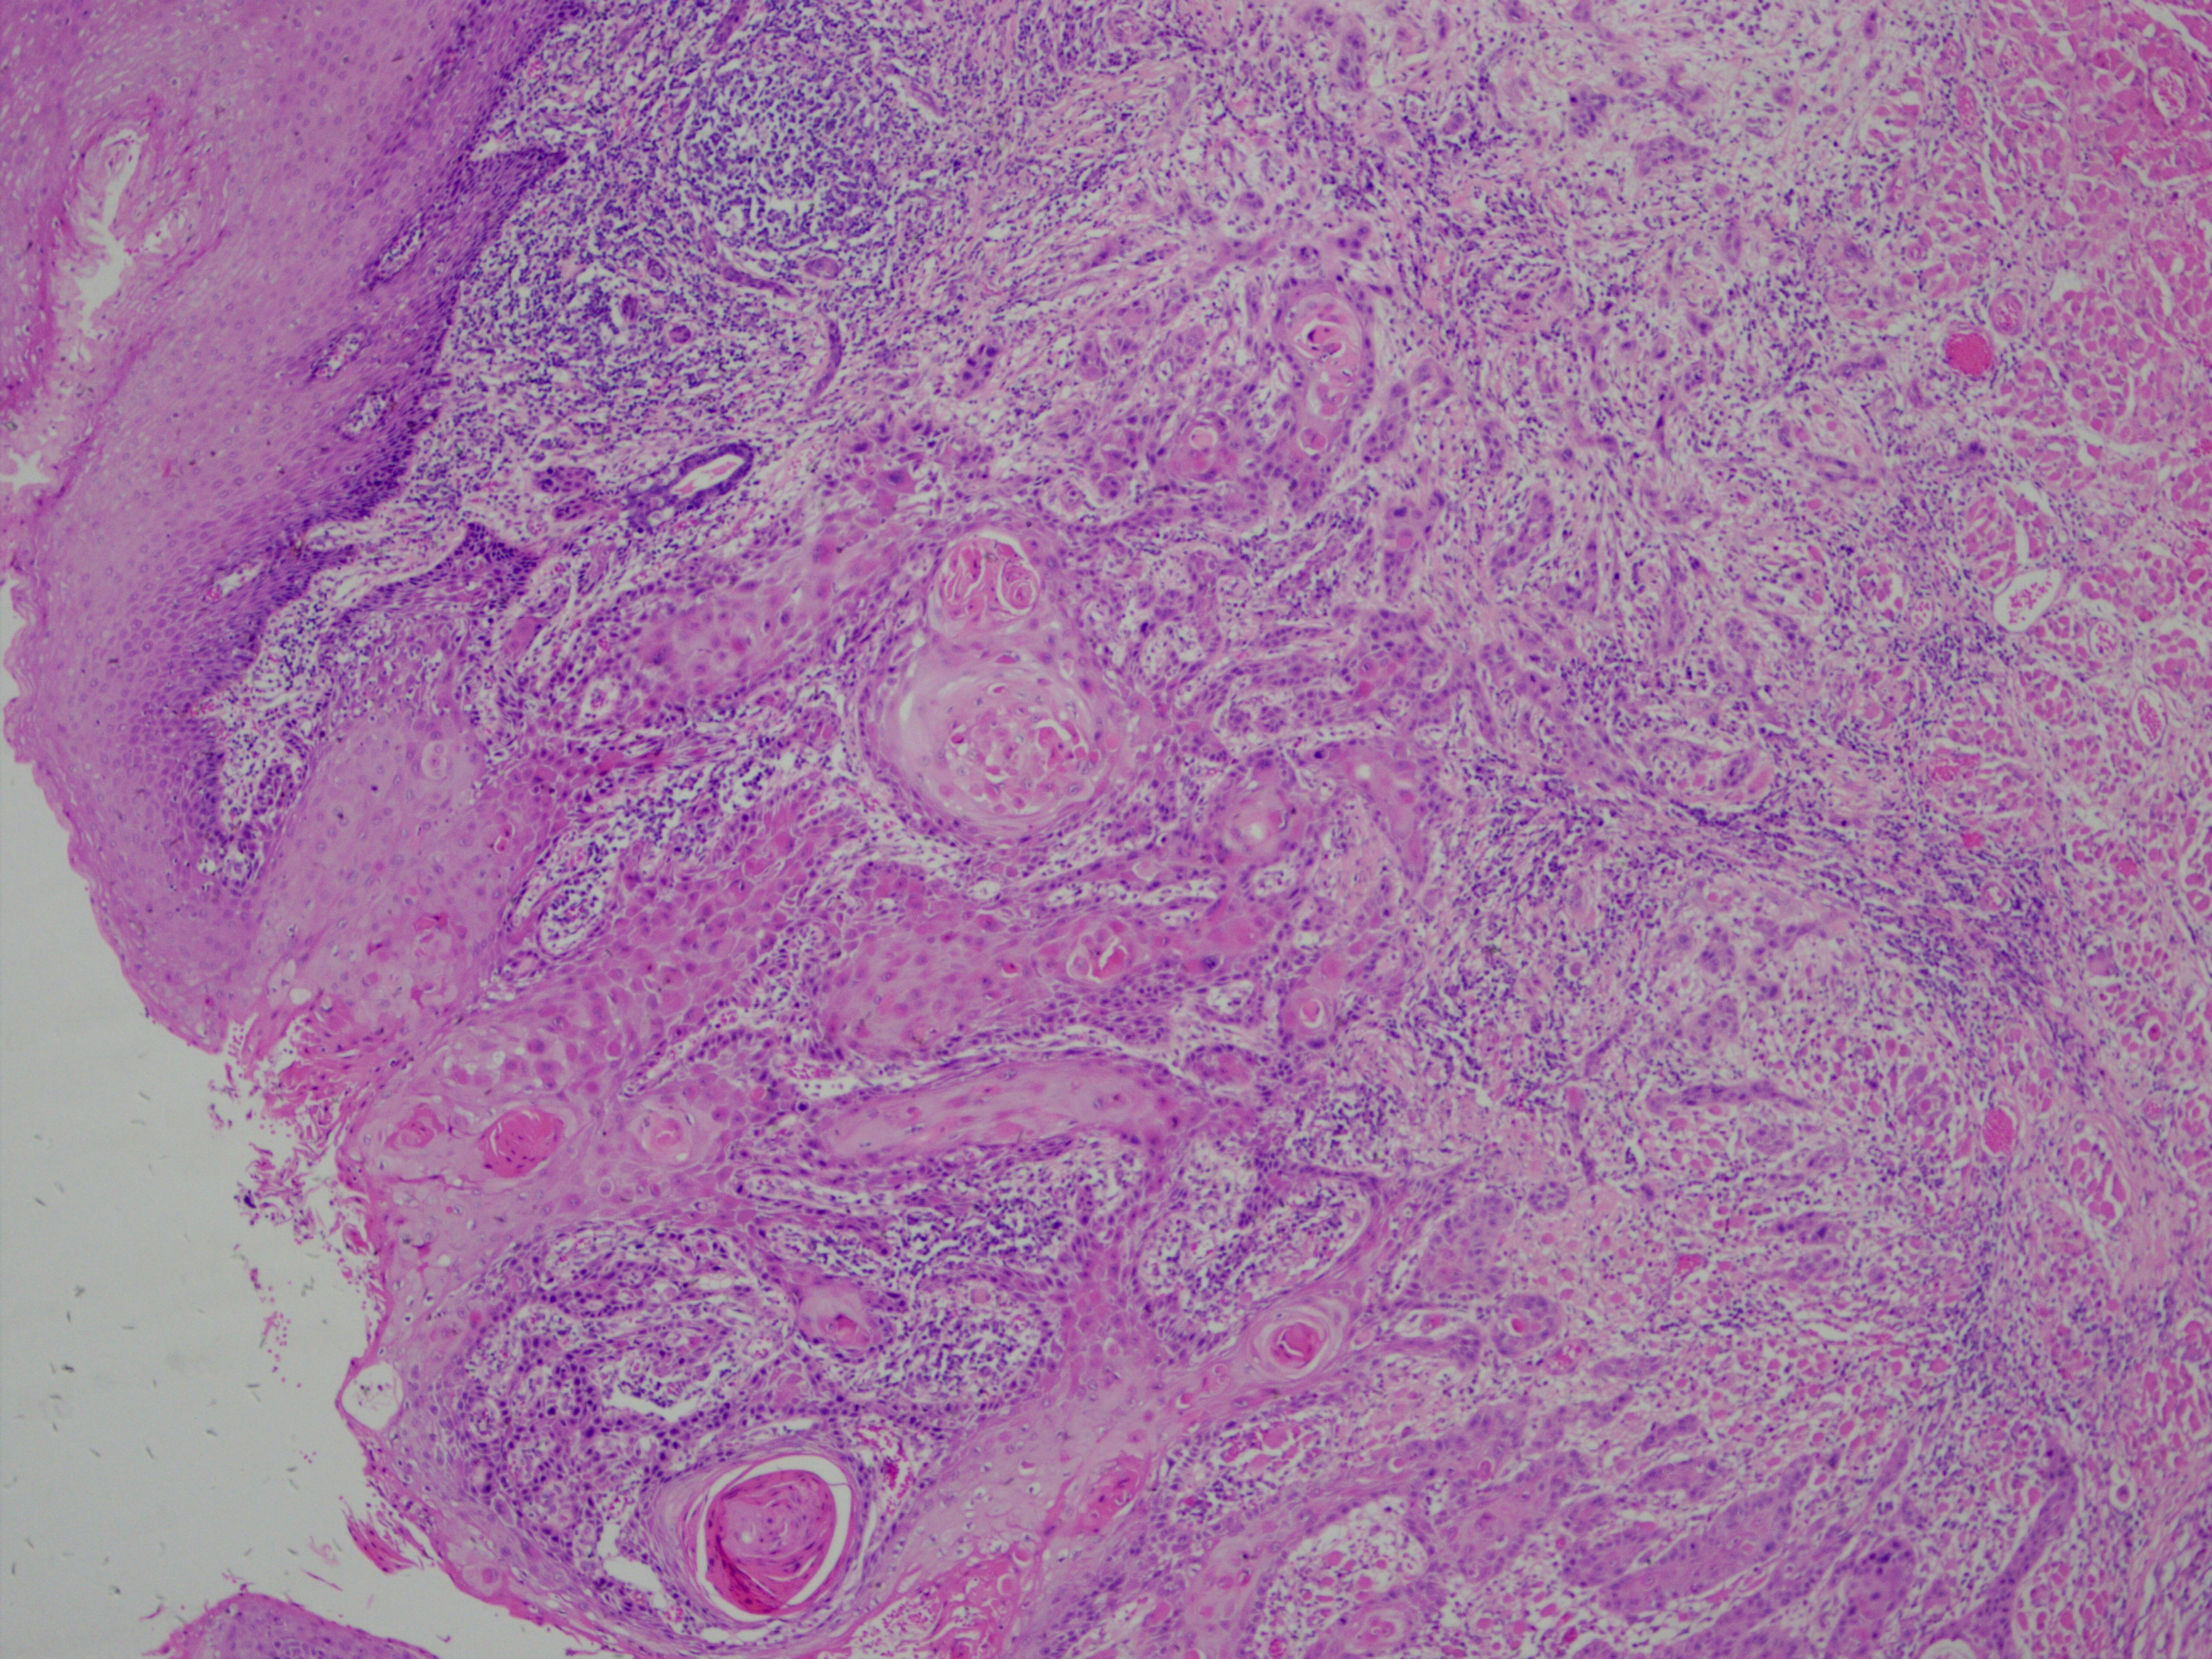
Figure 1. H&E, original magnification x40.
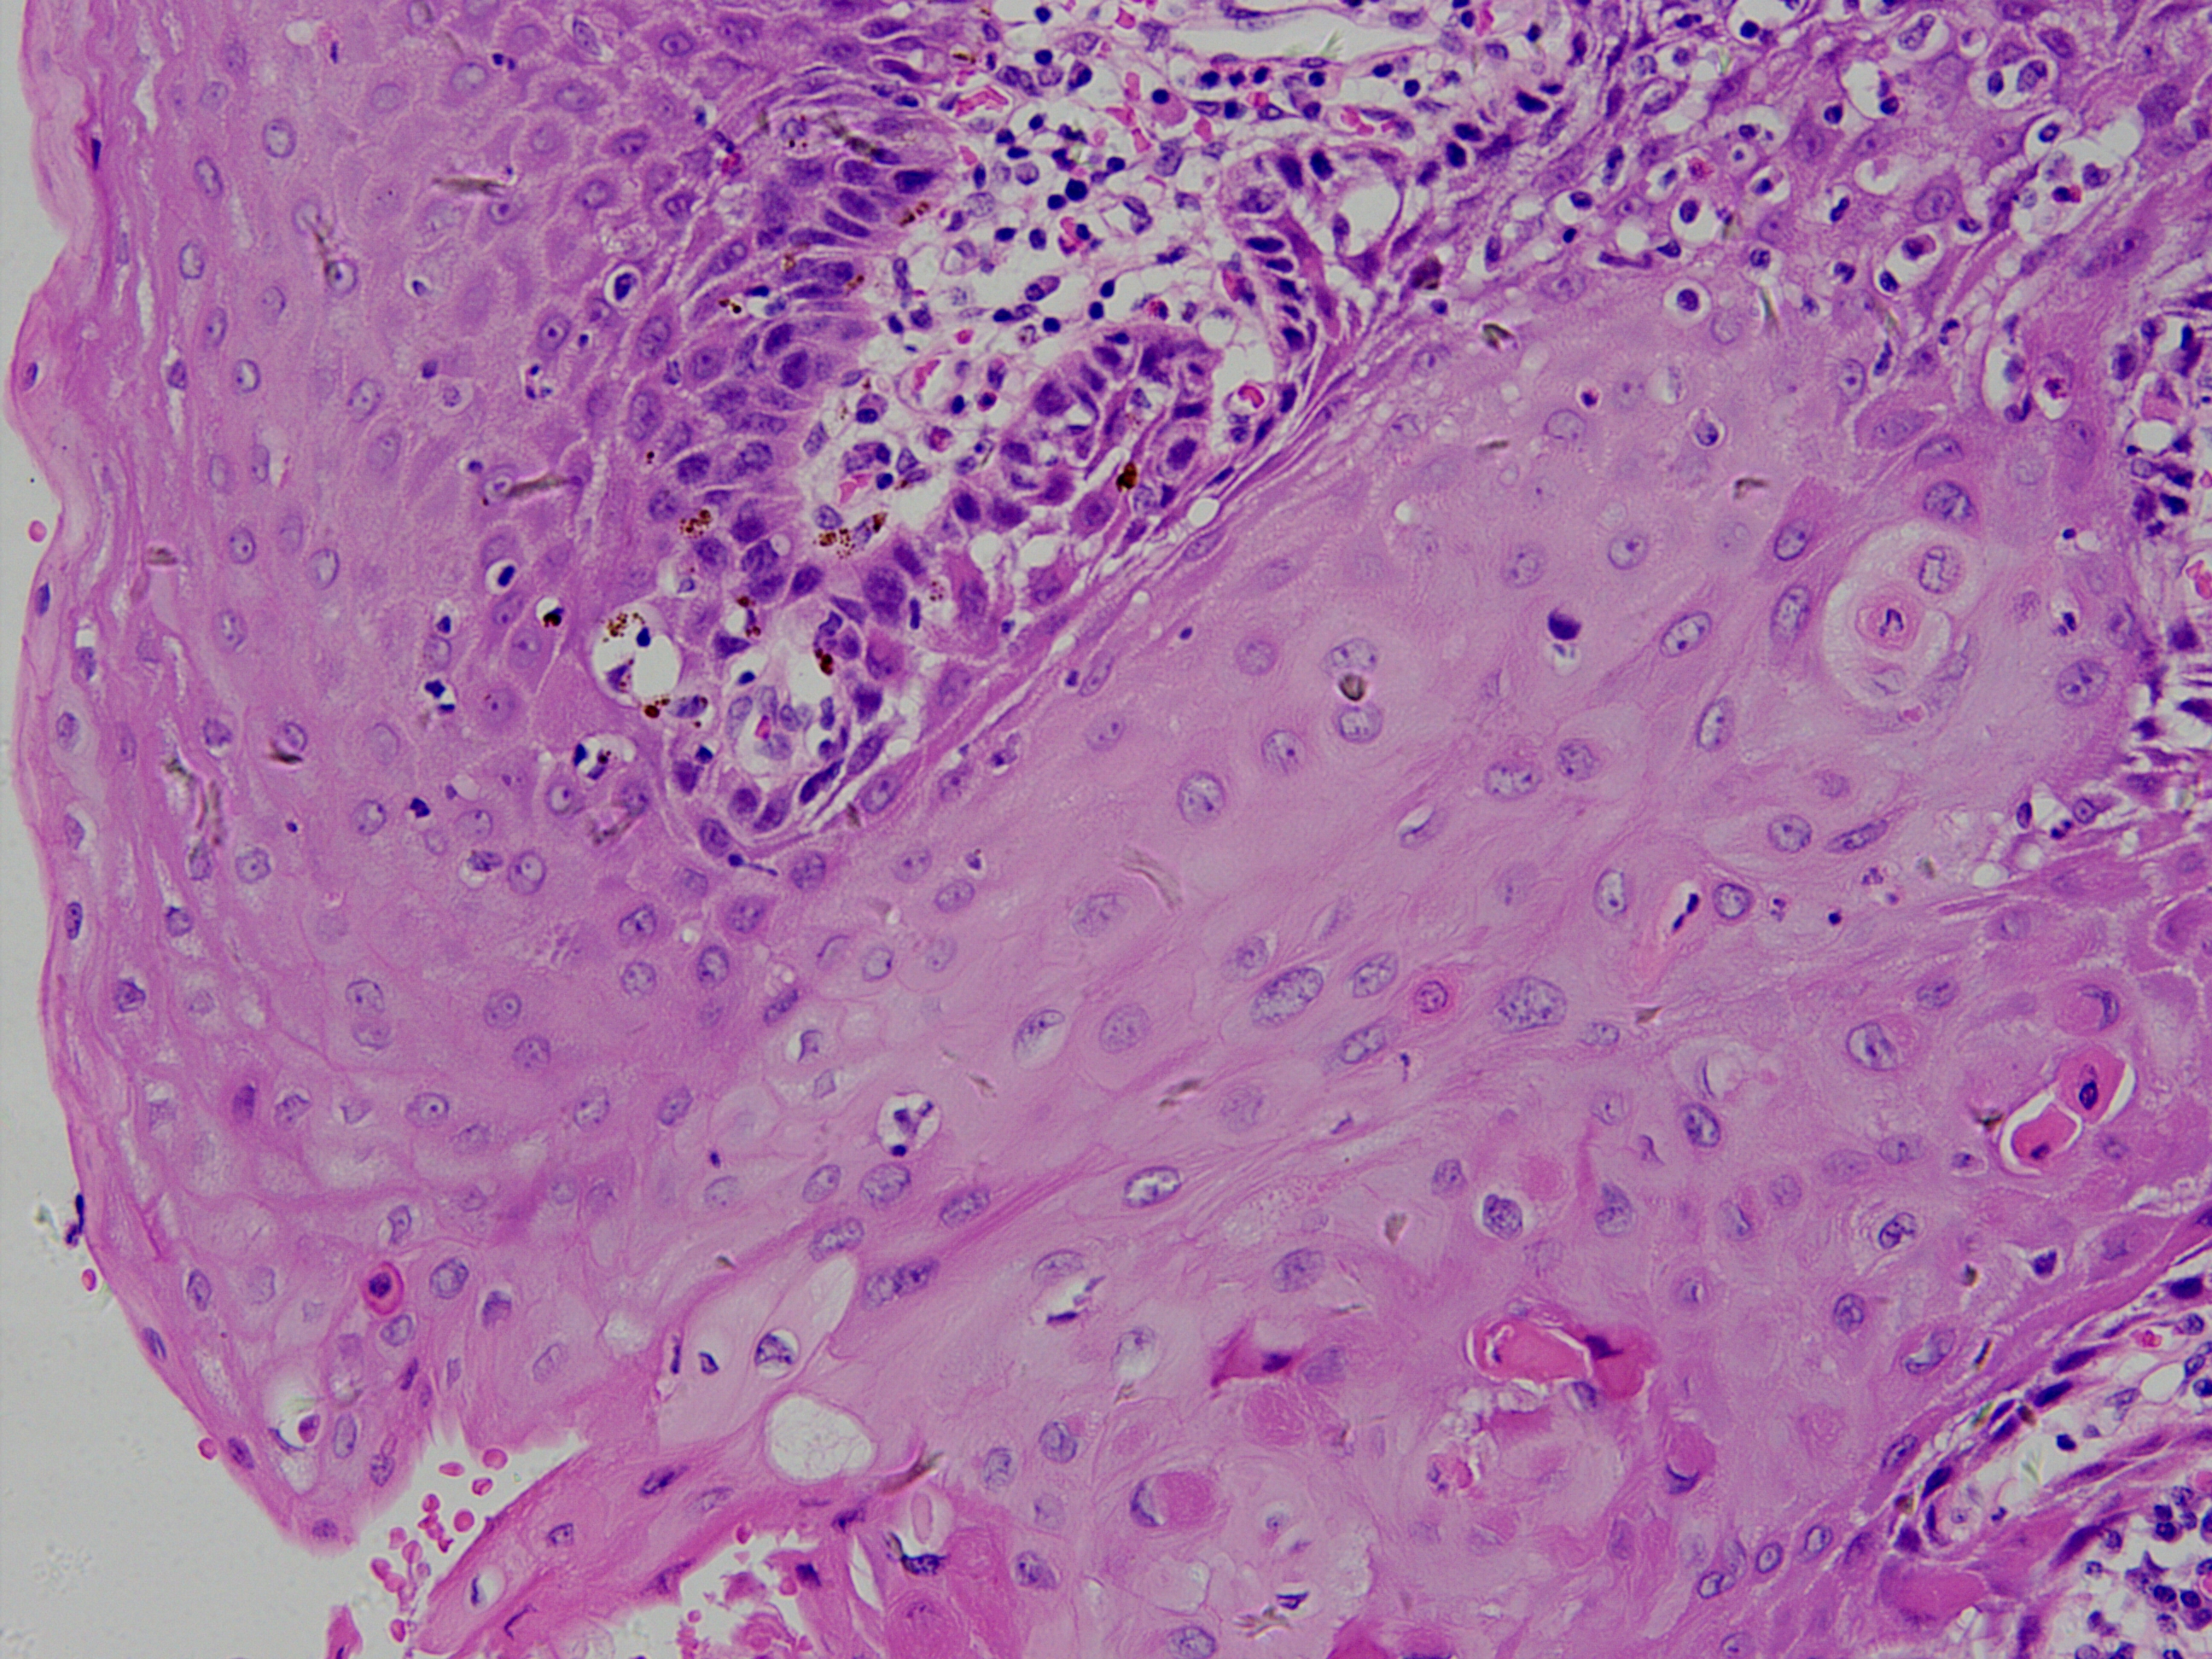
Figure 2. H&E, original magnification x200.
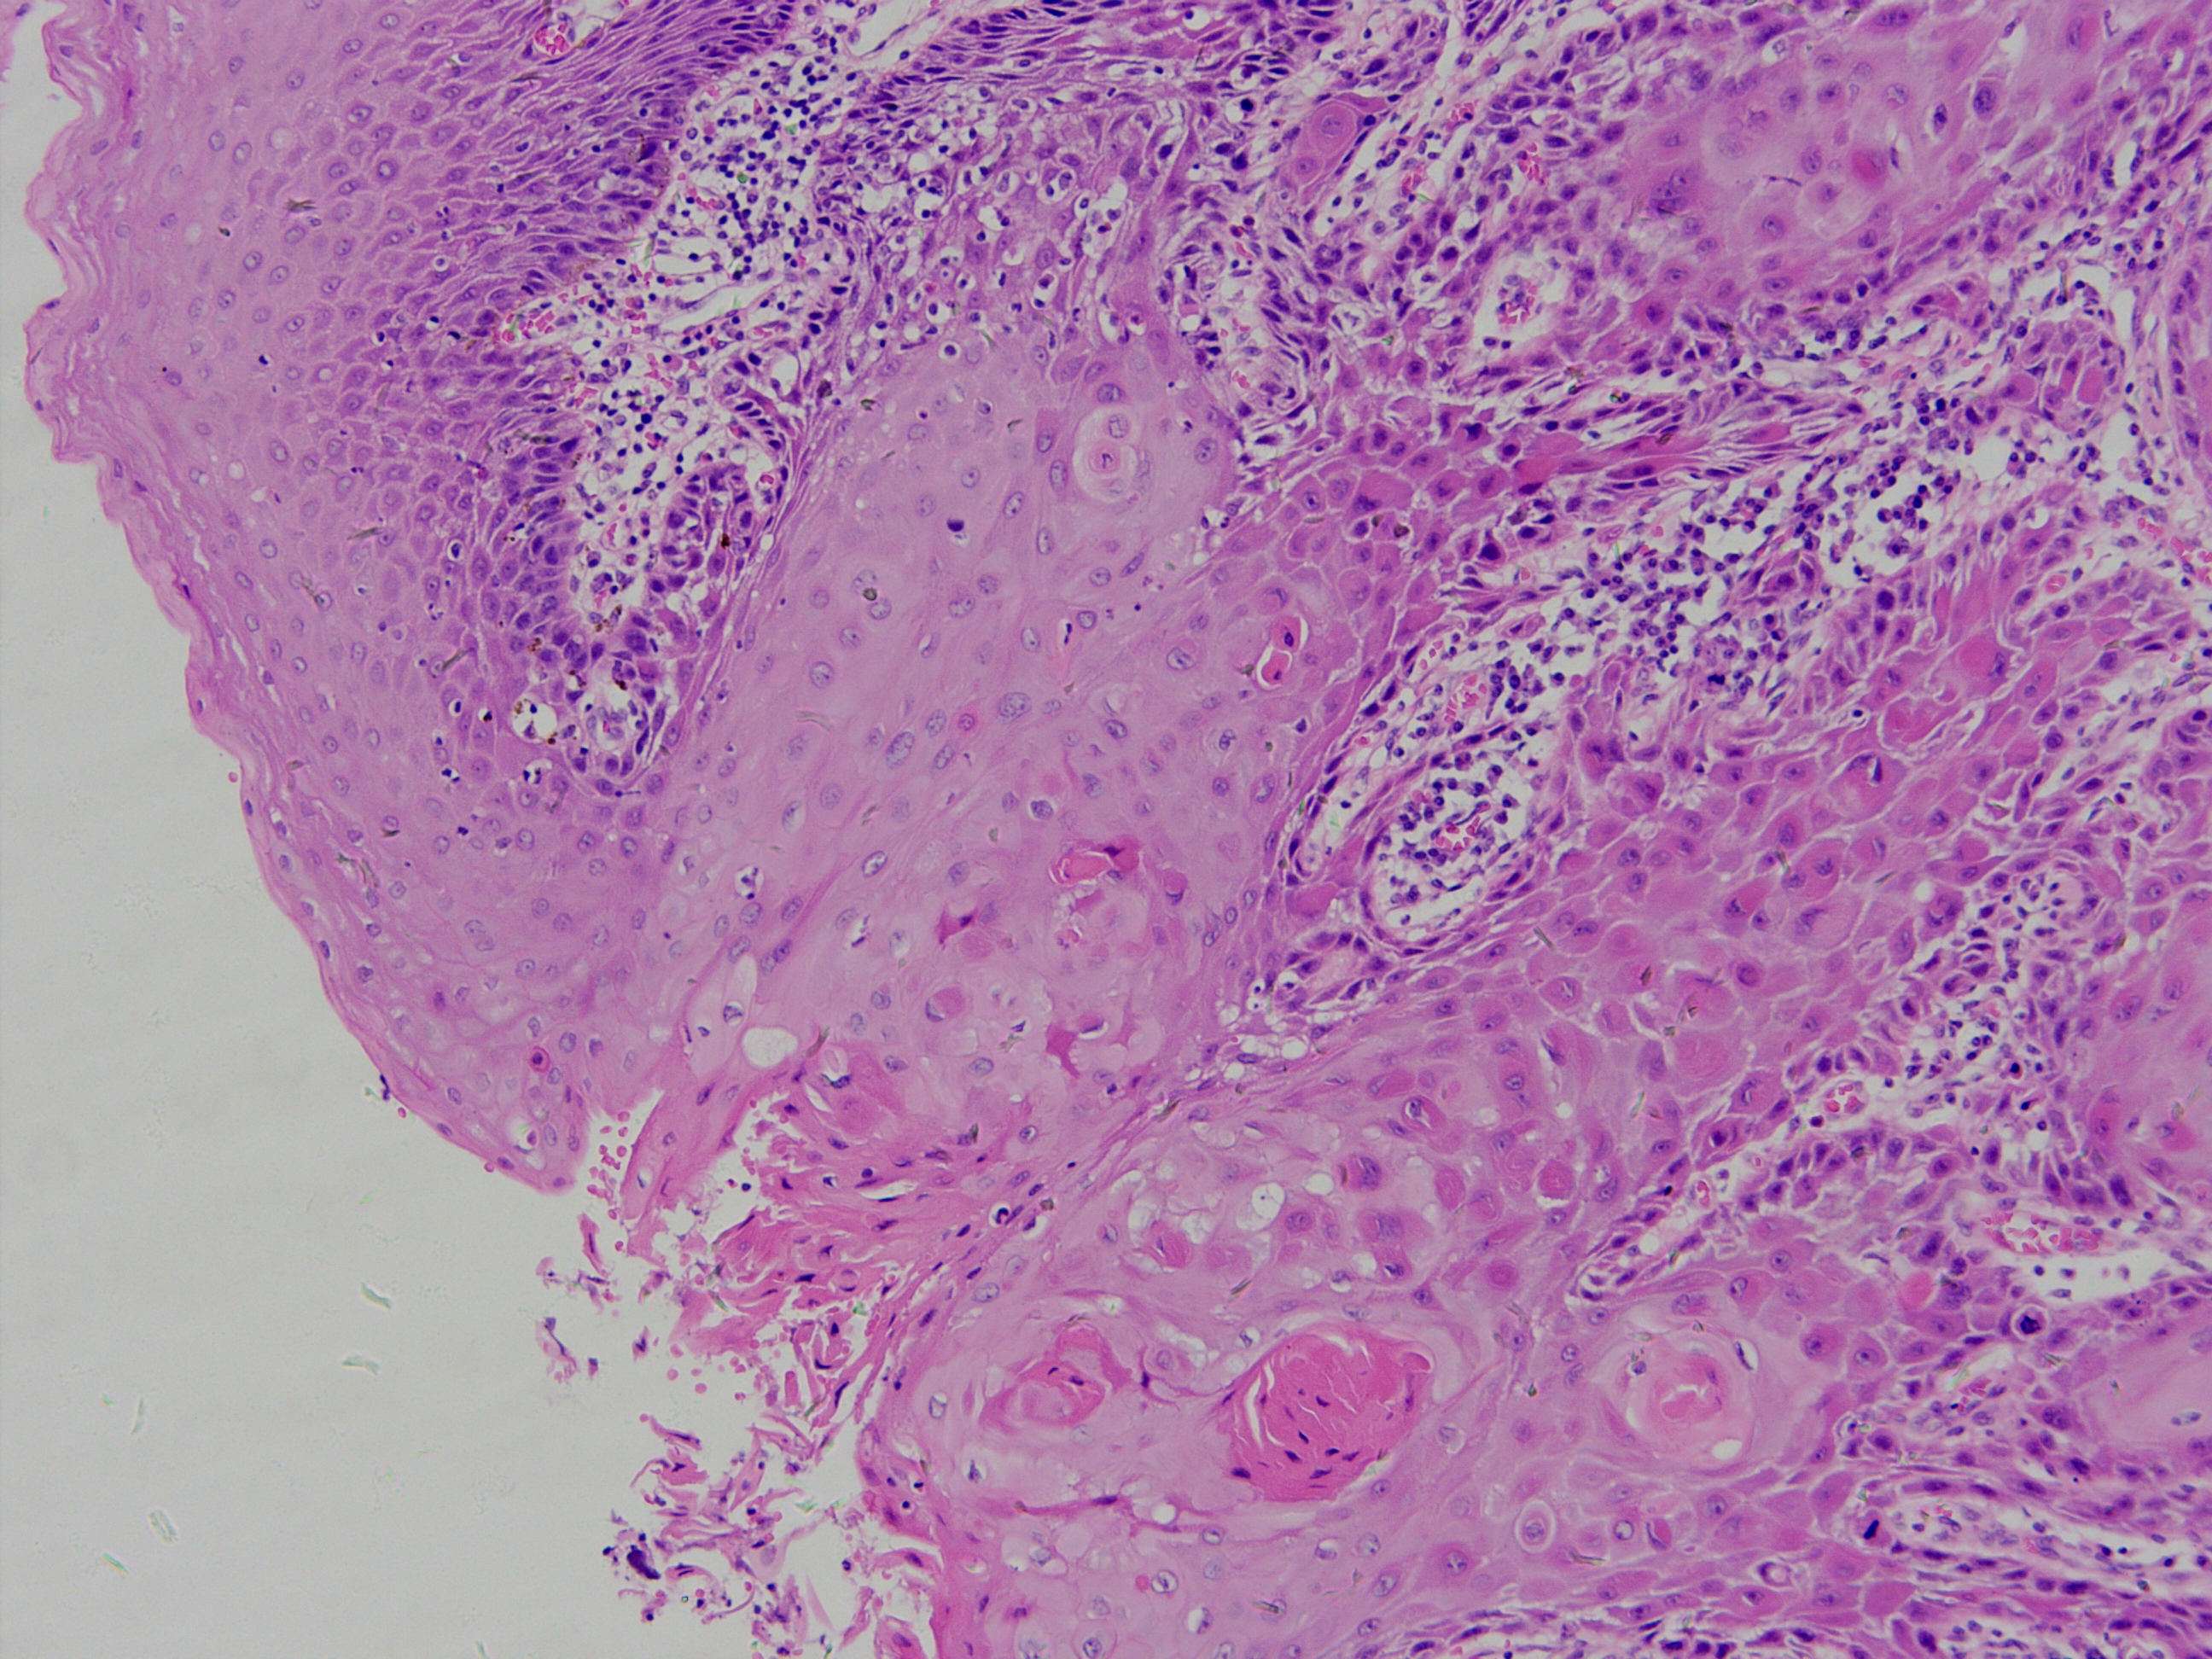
Figure 3. H&E, original magnification x100.
H&E-stained tissue from a patient who had surgery for a lesion of the tongue. The photos show the lesion.
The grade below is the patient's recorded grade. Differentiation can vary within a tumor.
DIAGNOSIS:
Well differentiated squamous cell carcinoma of the tongue.